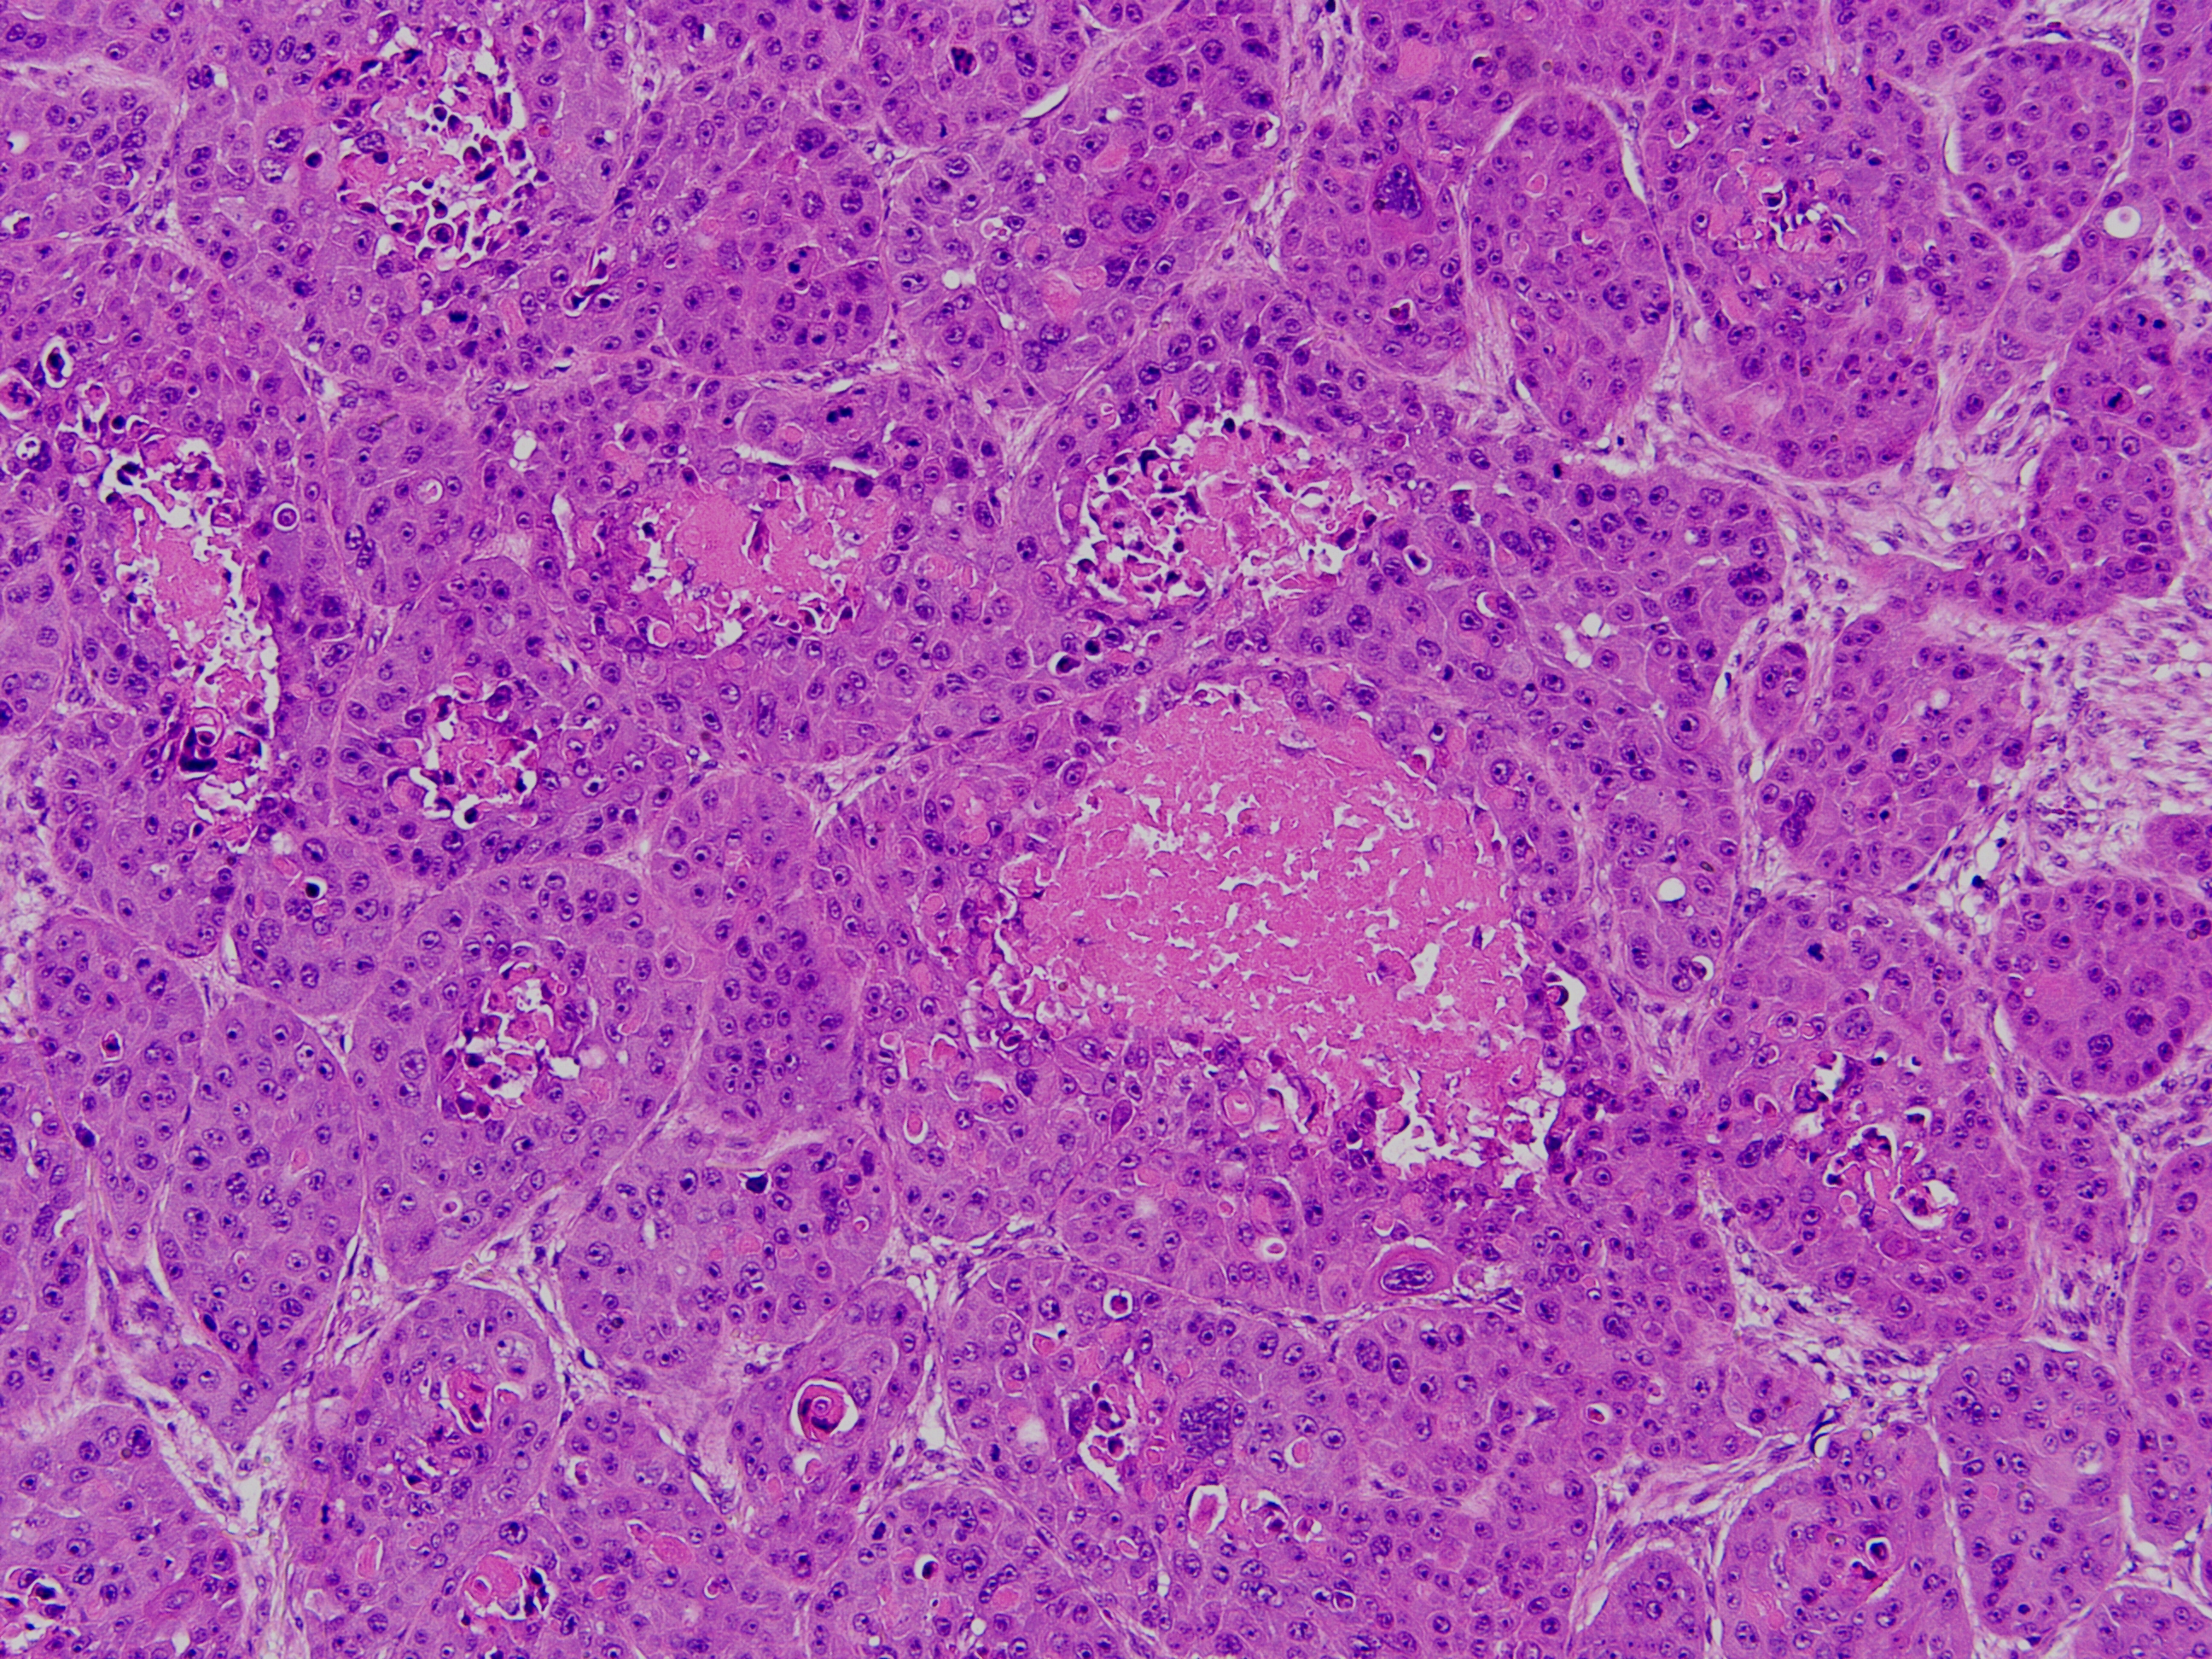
(H&E, ×100)
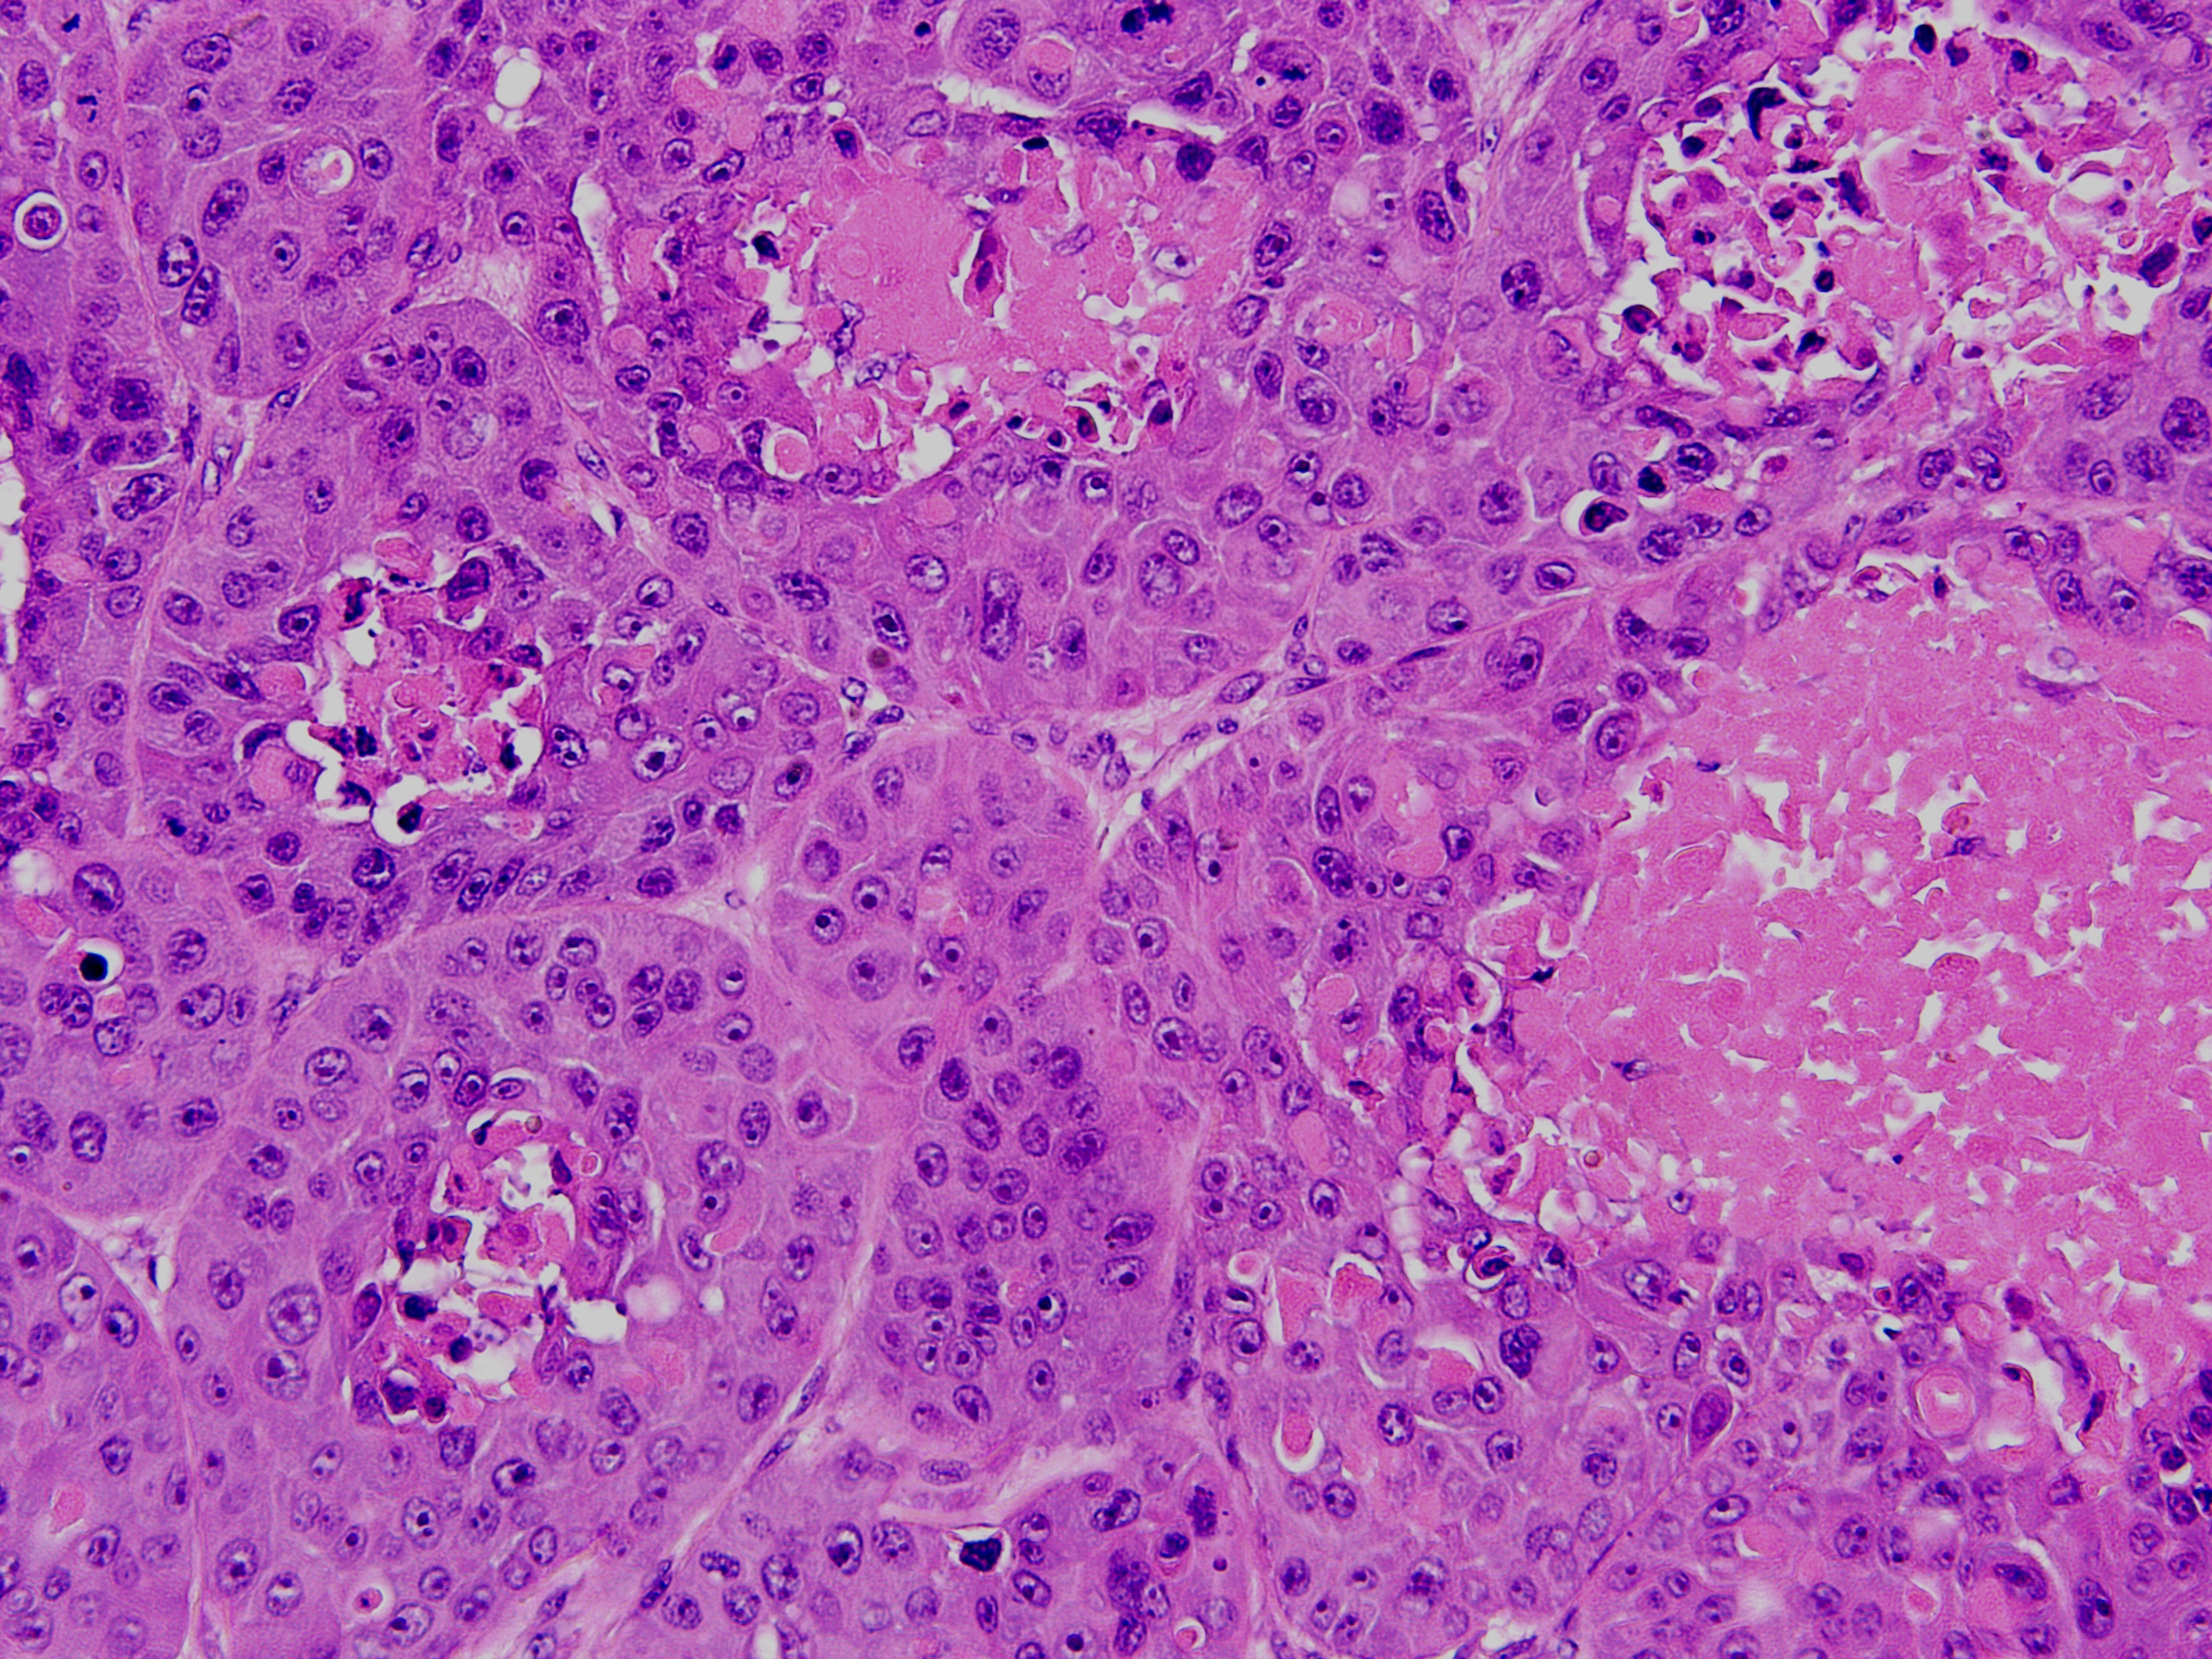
(H&E, ×200)
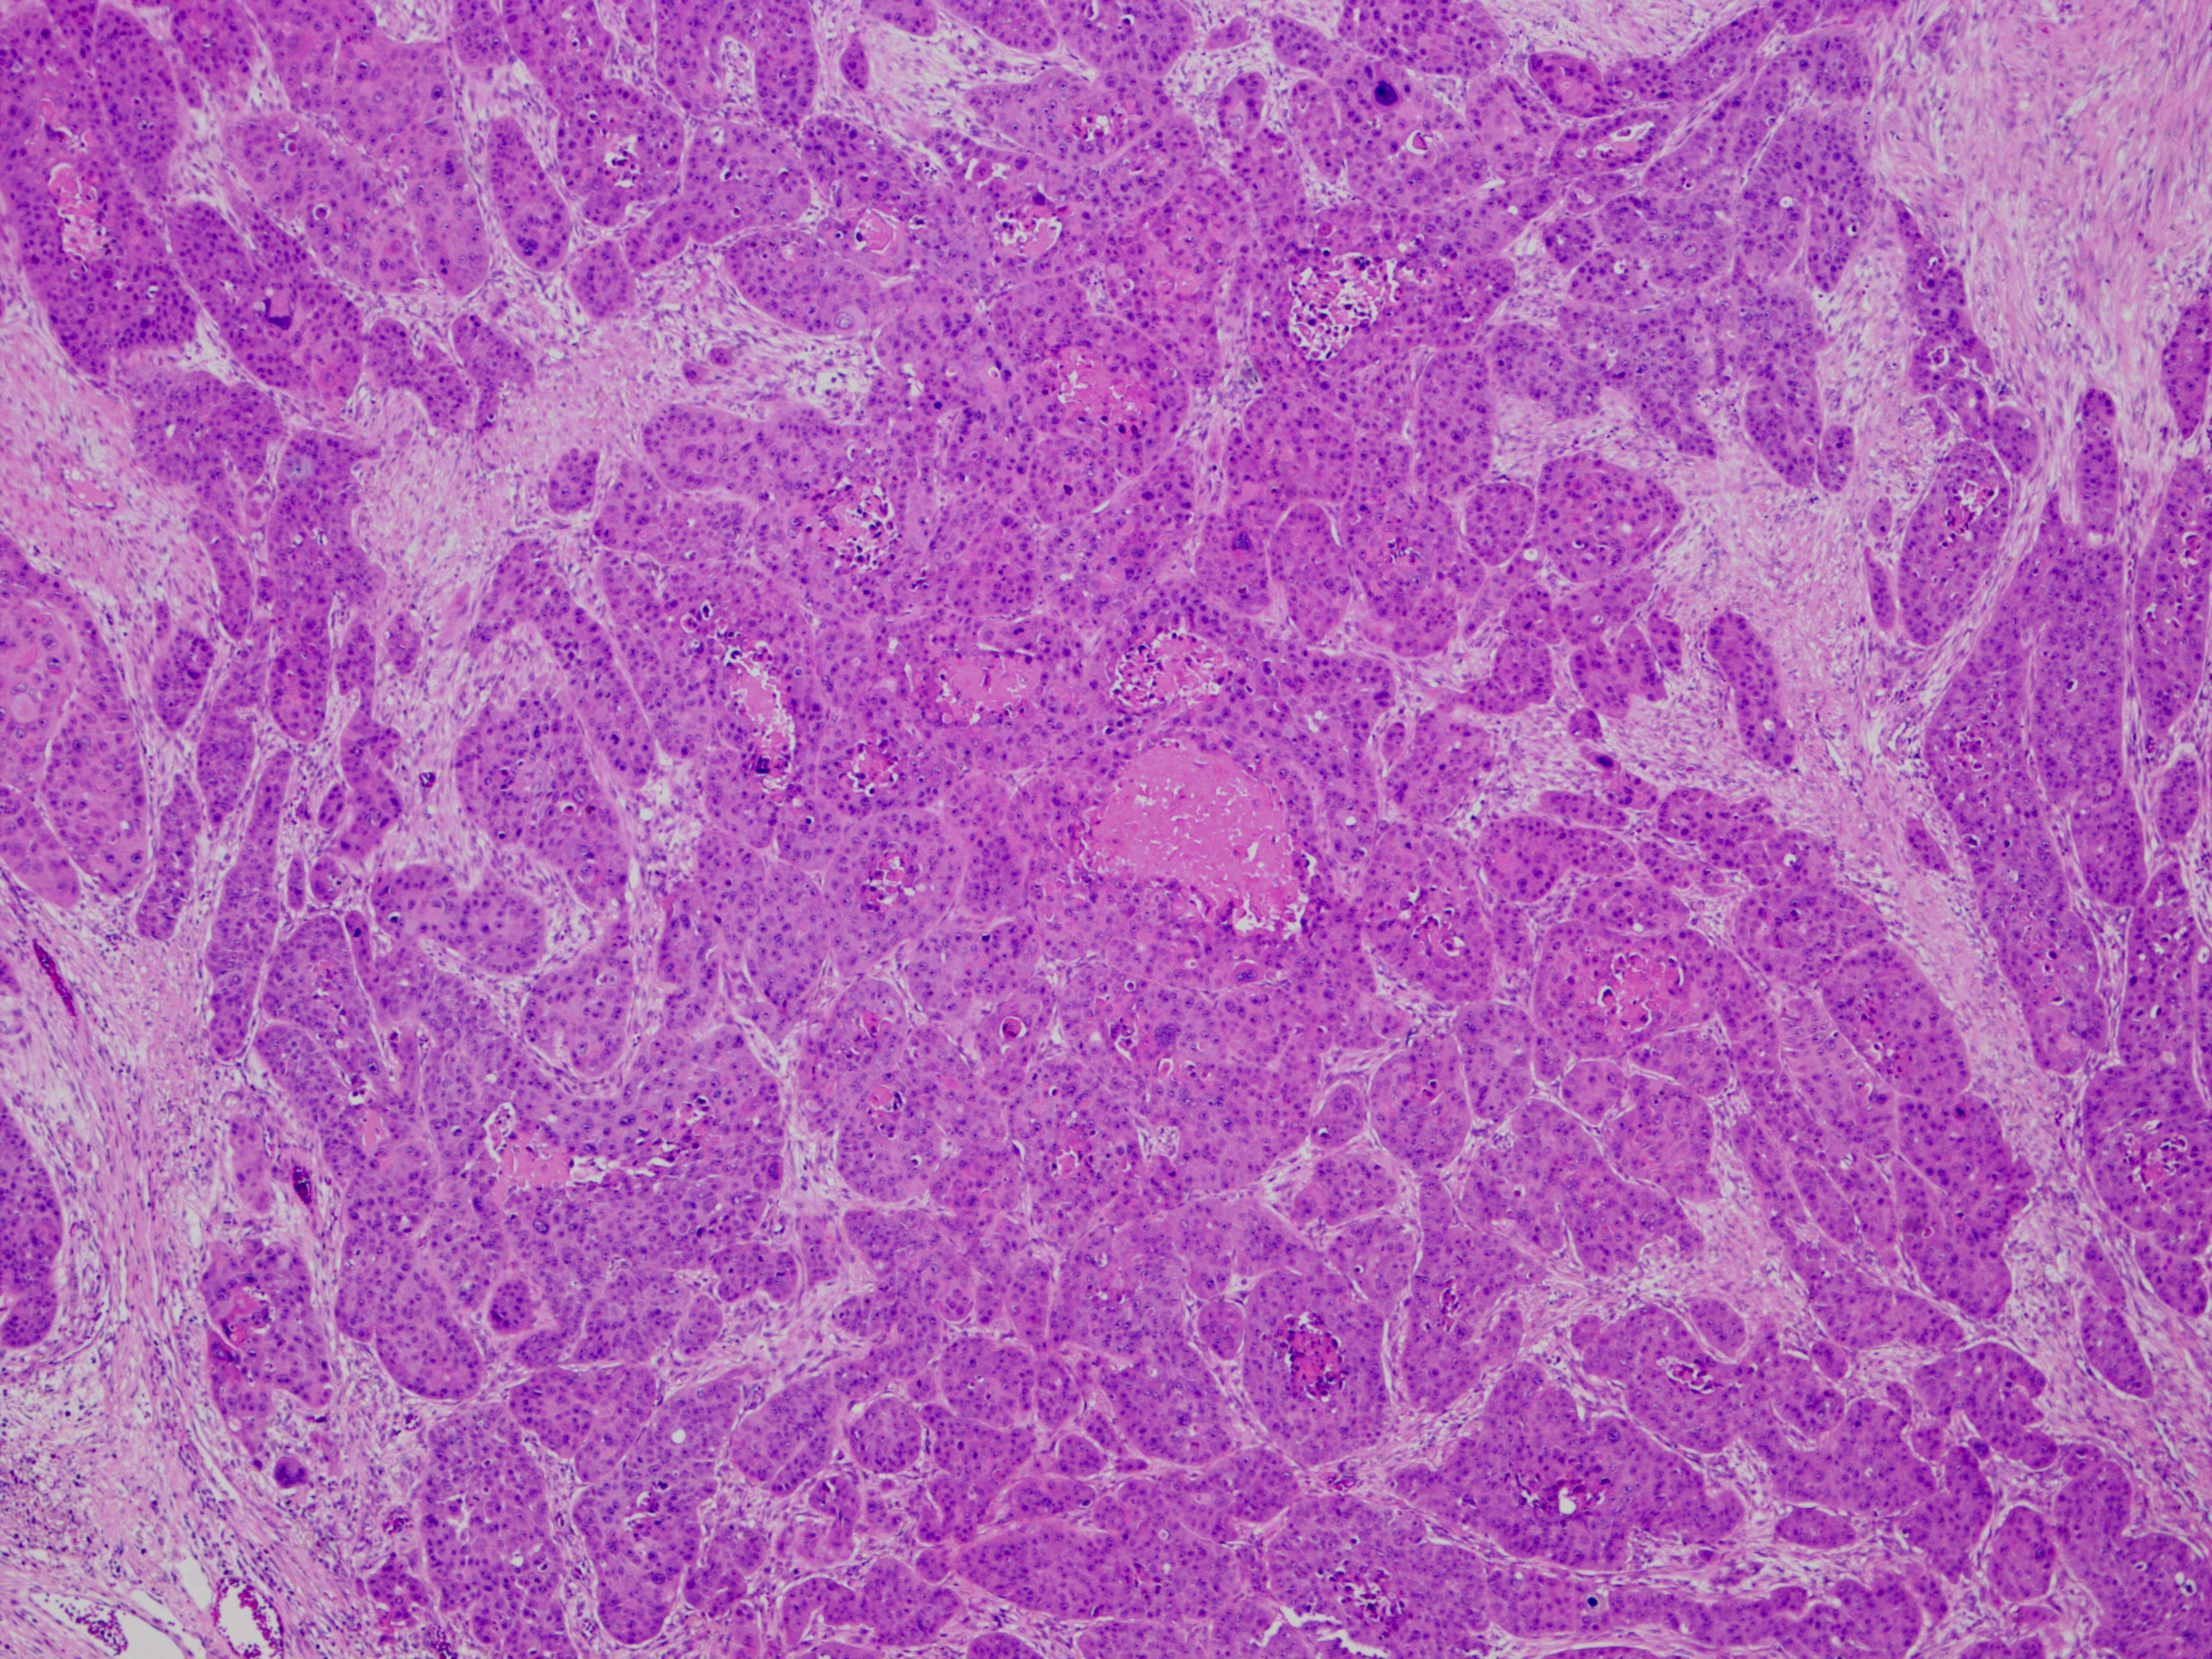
(H&E, ×40)
Histology of a lesion of the oropharynx or palate (H&E). The pathologist photographed the tumor core.
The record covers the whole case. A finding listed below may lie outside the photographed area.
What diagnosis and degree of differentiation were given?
Squamous cell carcinoma, moderately differentiated.
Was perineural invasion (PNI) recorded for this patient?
No, none was recorded.
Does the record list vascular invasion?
No.
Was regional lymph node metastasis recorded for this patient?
No.
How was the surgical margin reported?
Clear of tumor.